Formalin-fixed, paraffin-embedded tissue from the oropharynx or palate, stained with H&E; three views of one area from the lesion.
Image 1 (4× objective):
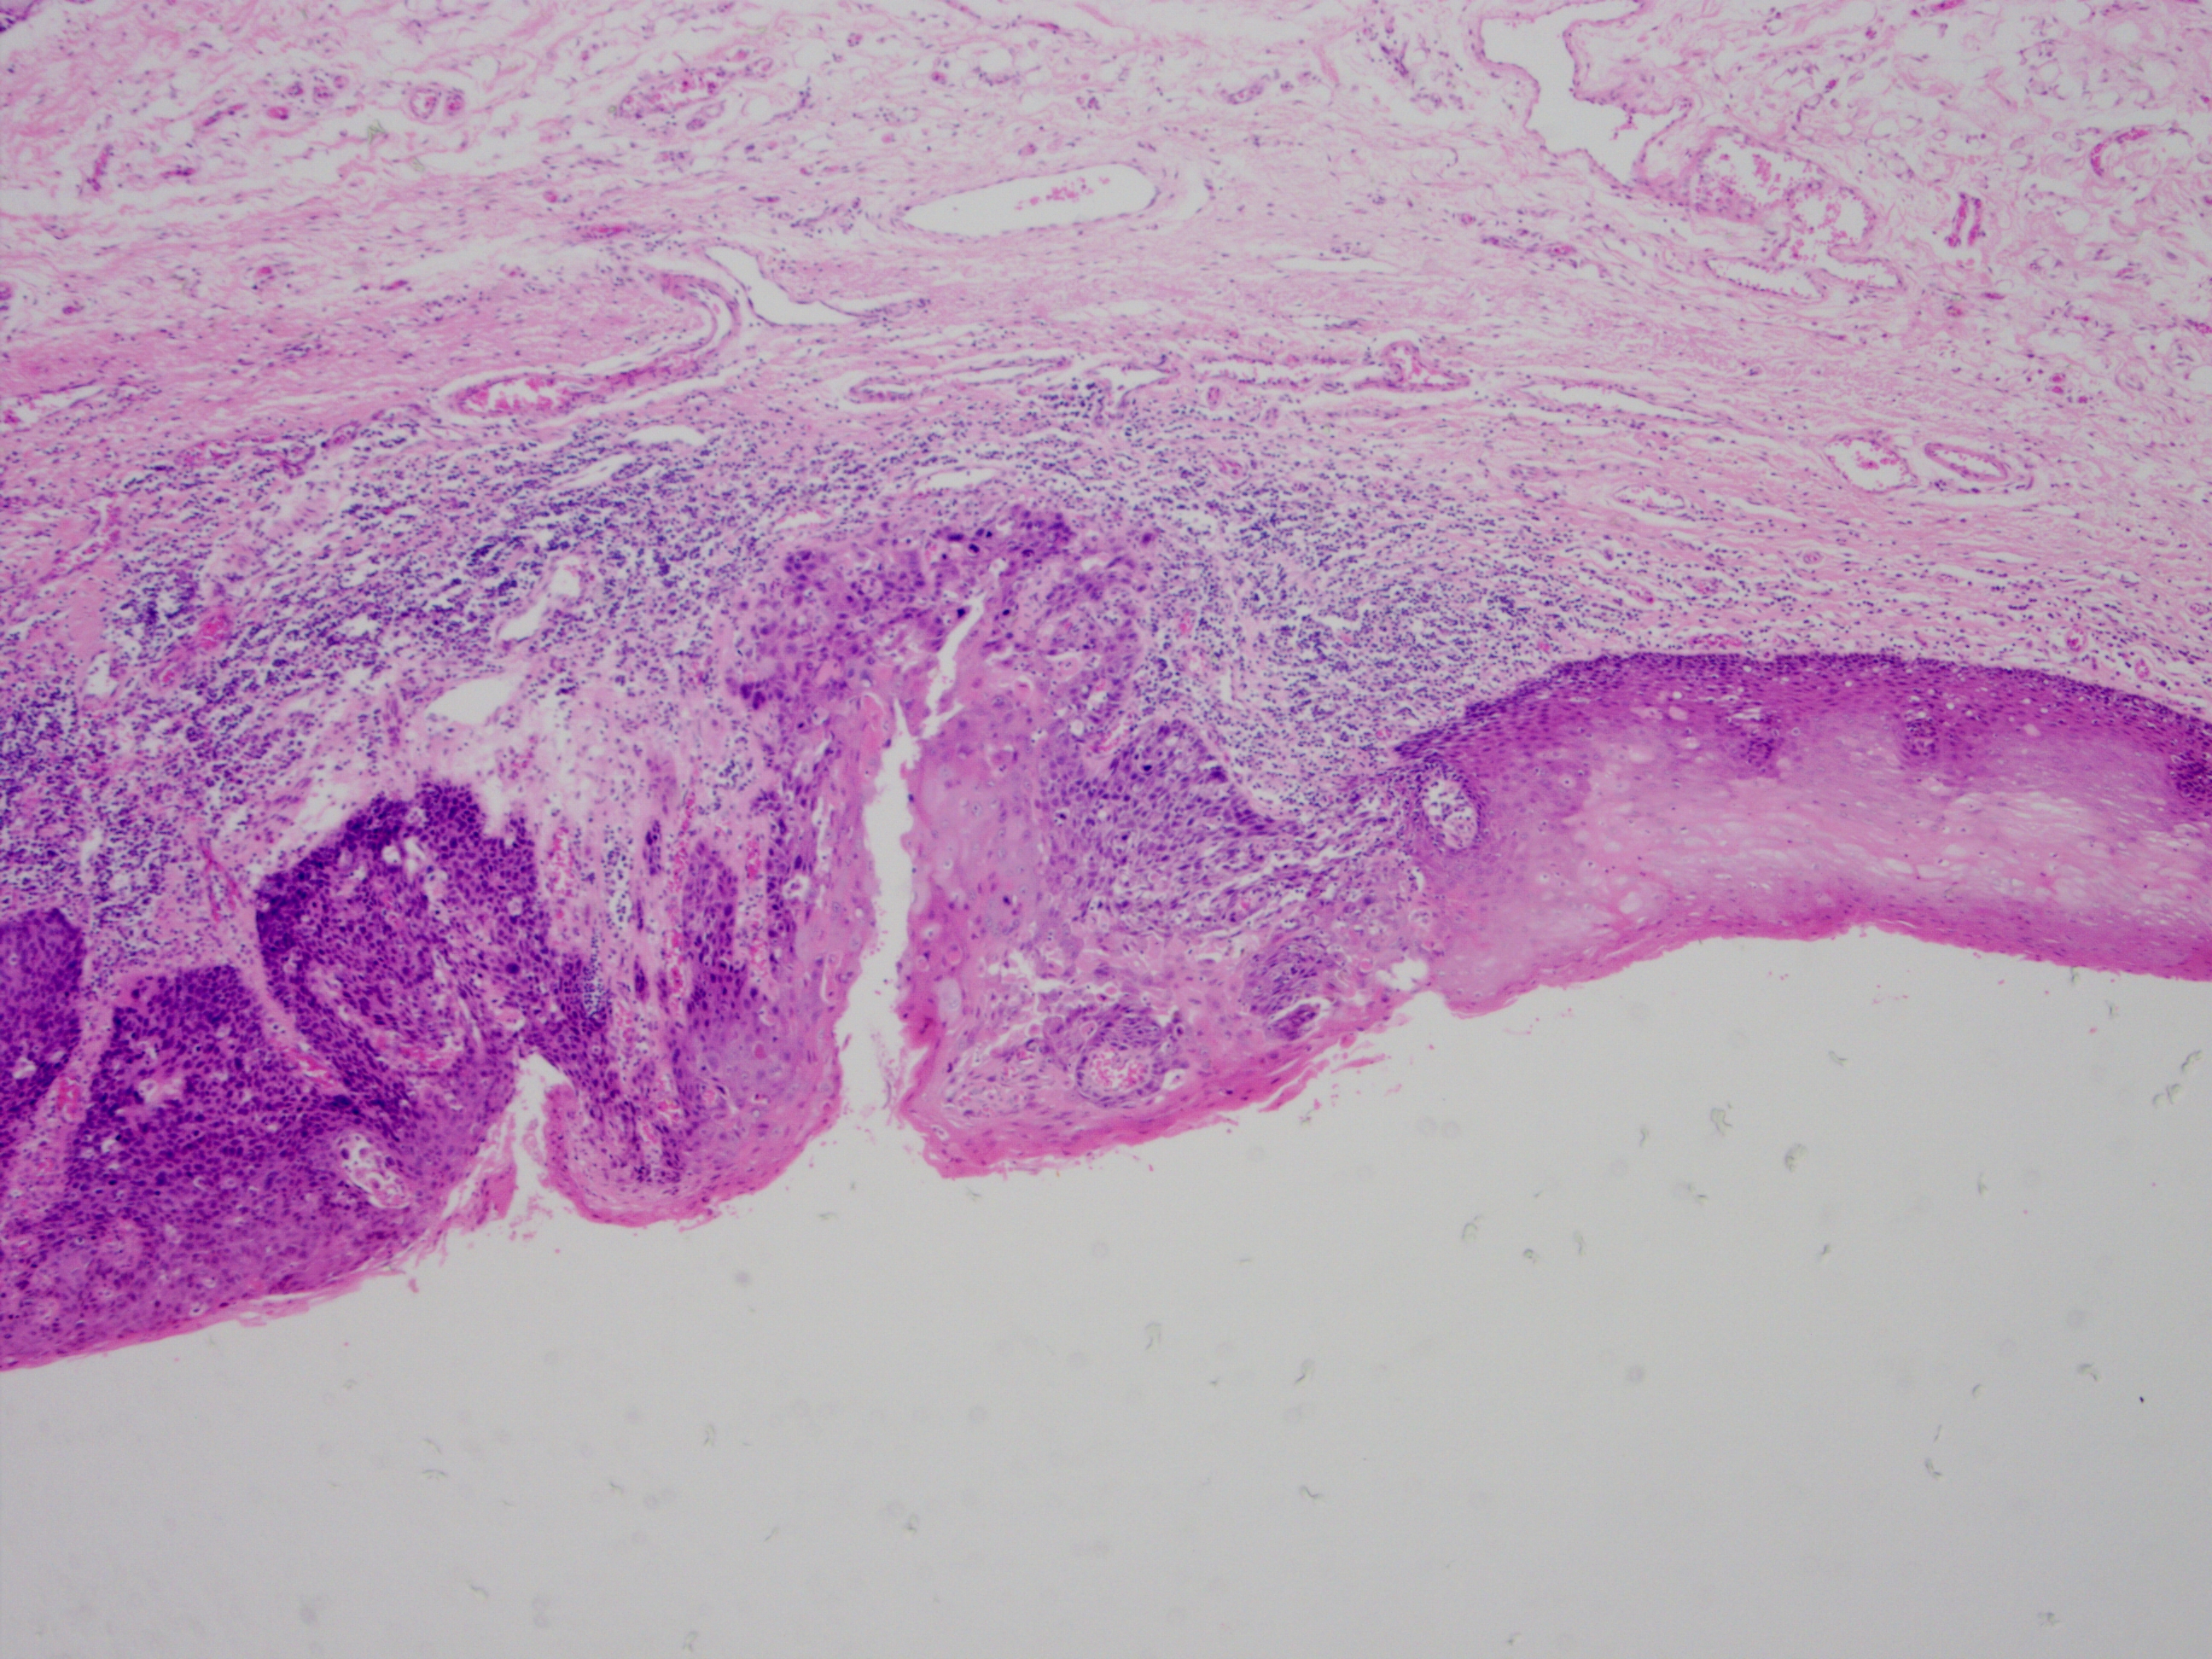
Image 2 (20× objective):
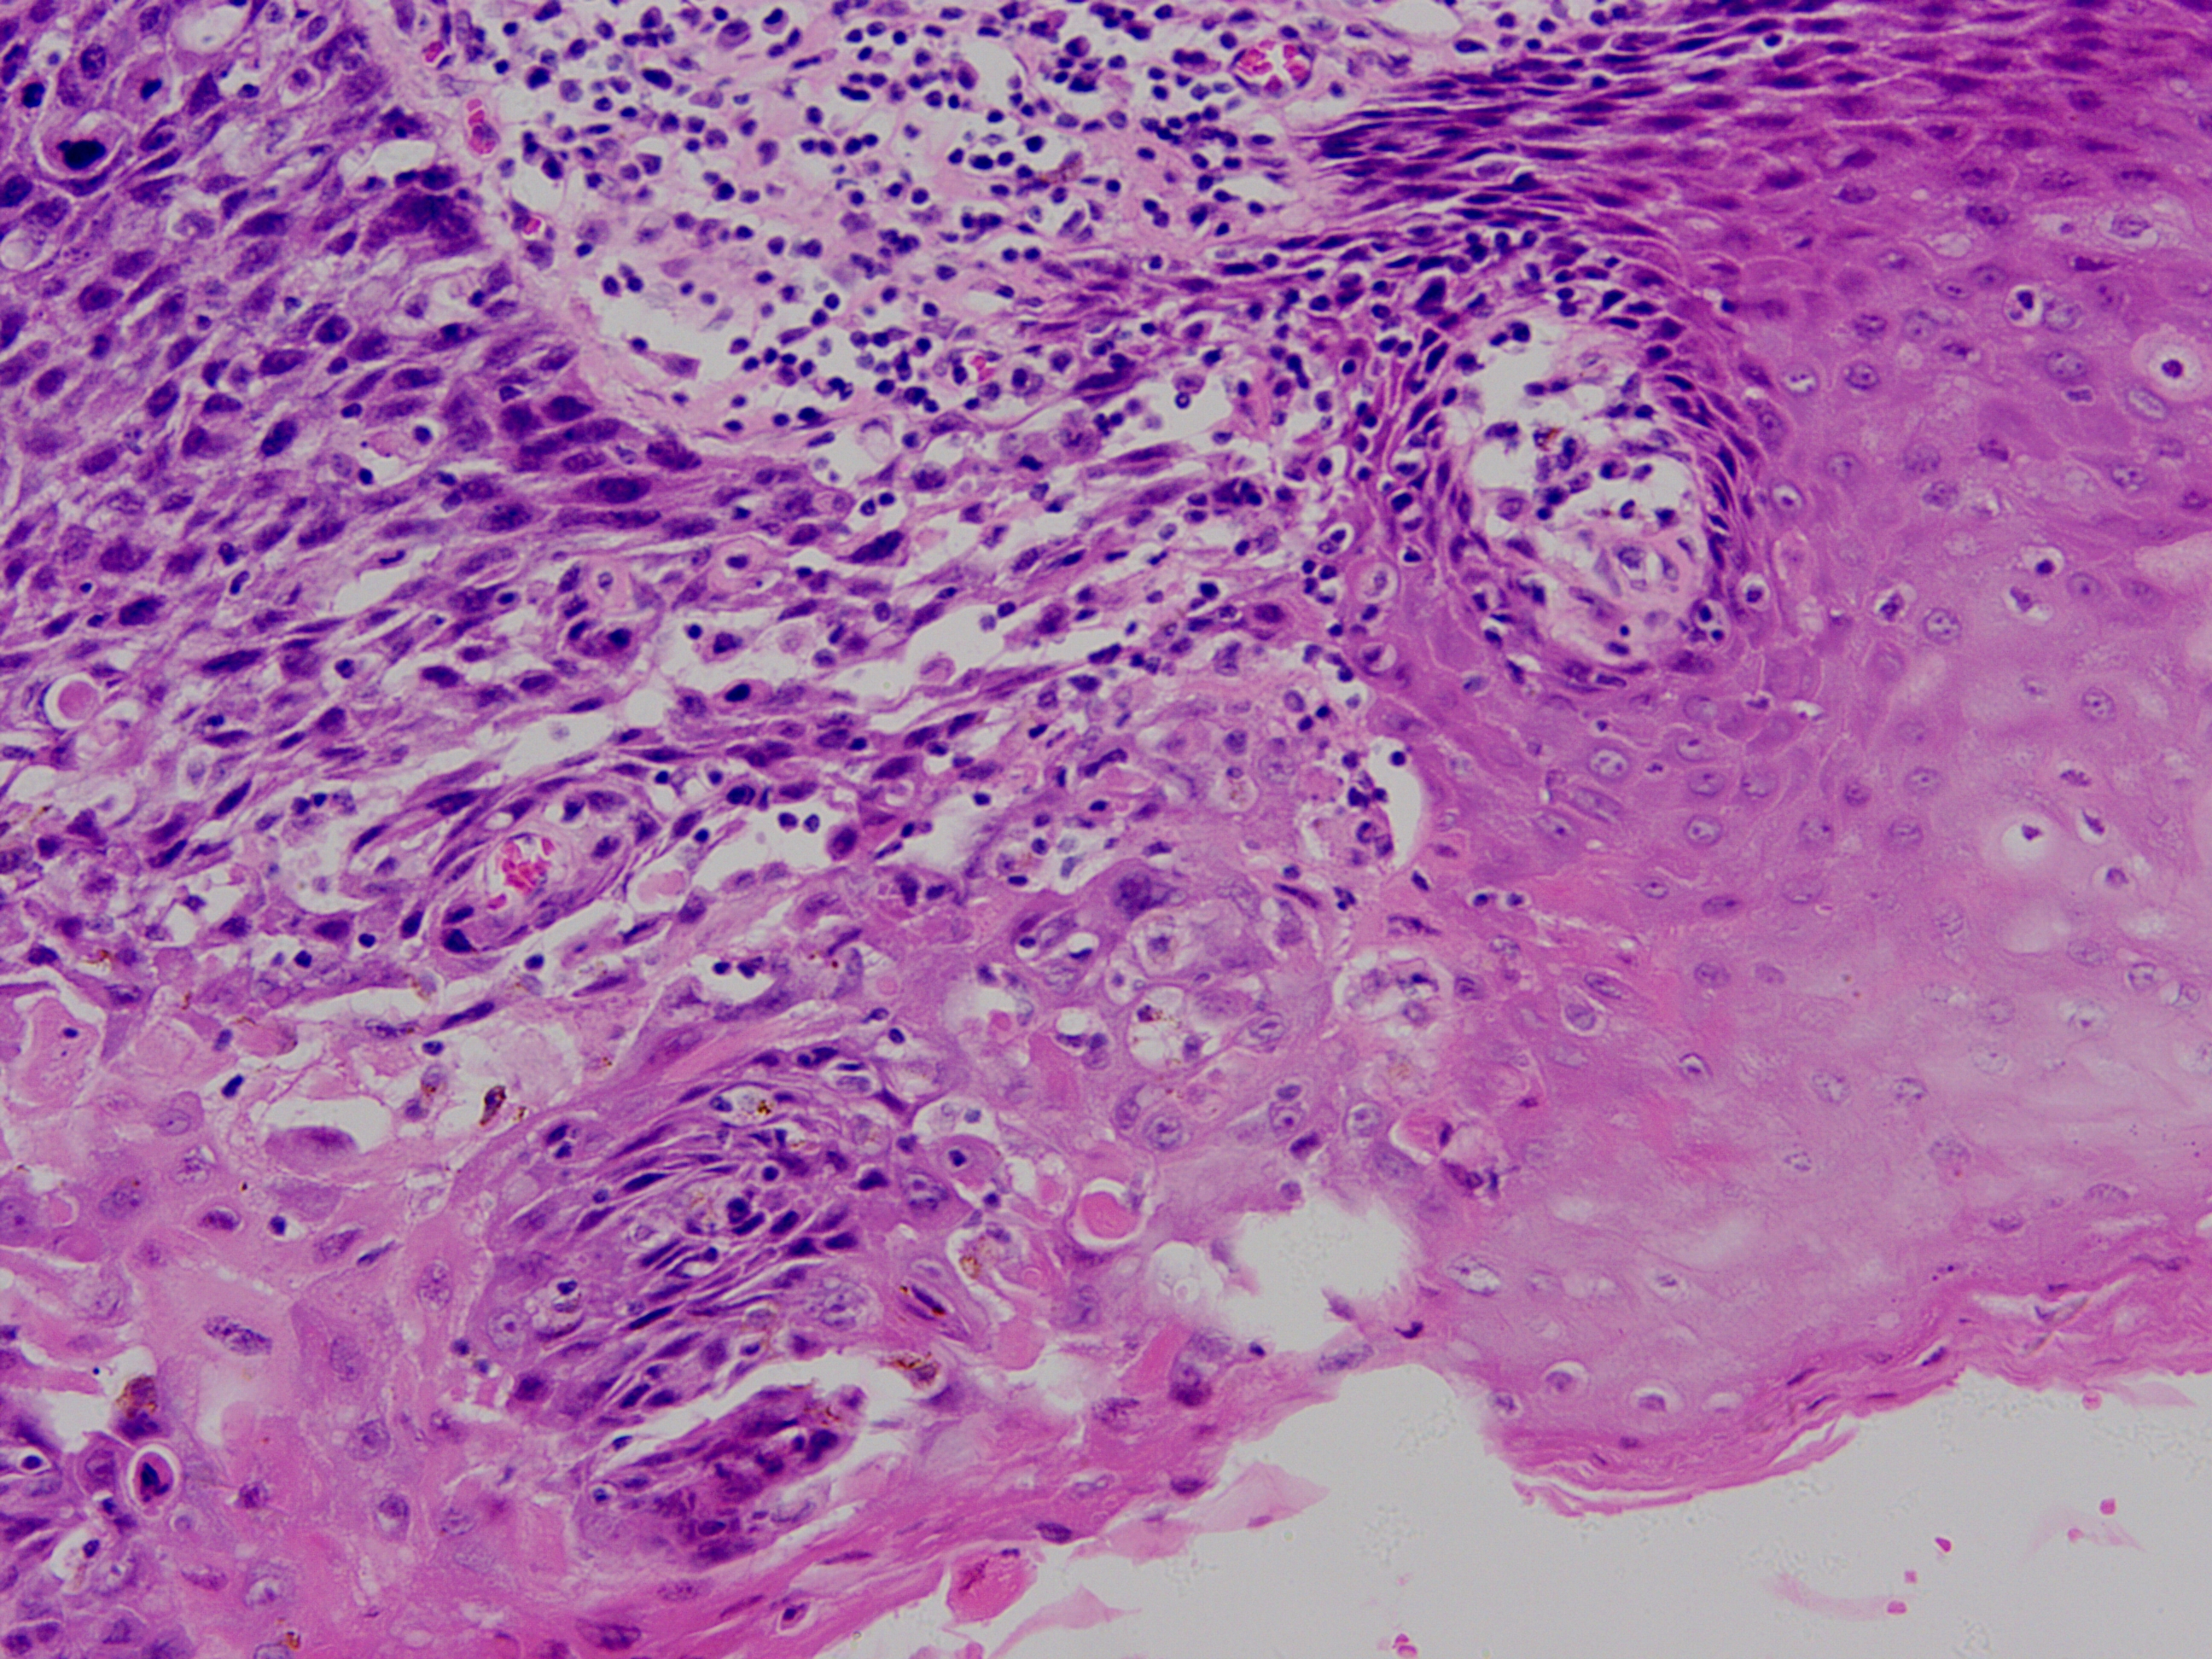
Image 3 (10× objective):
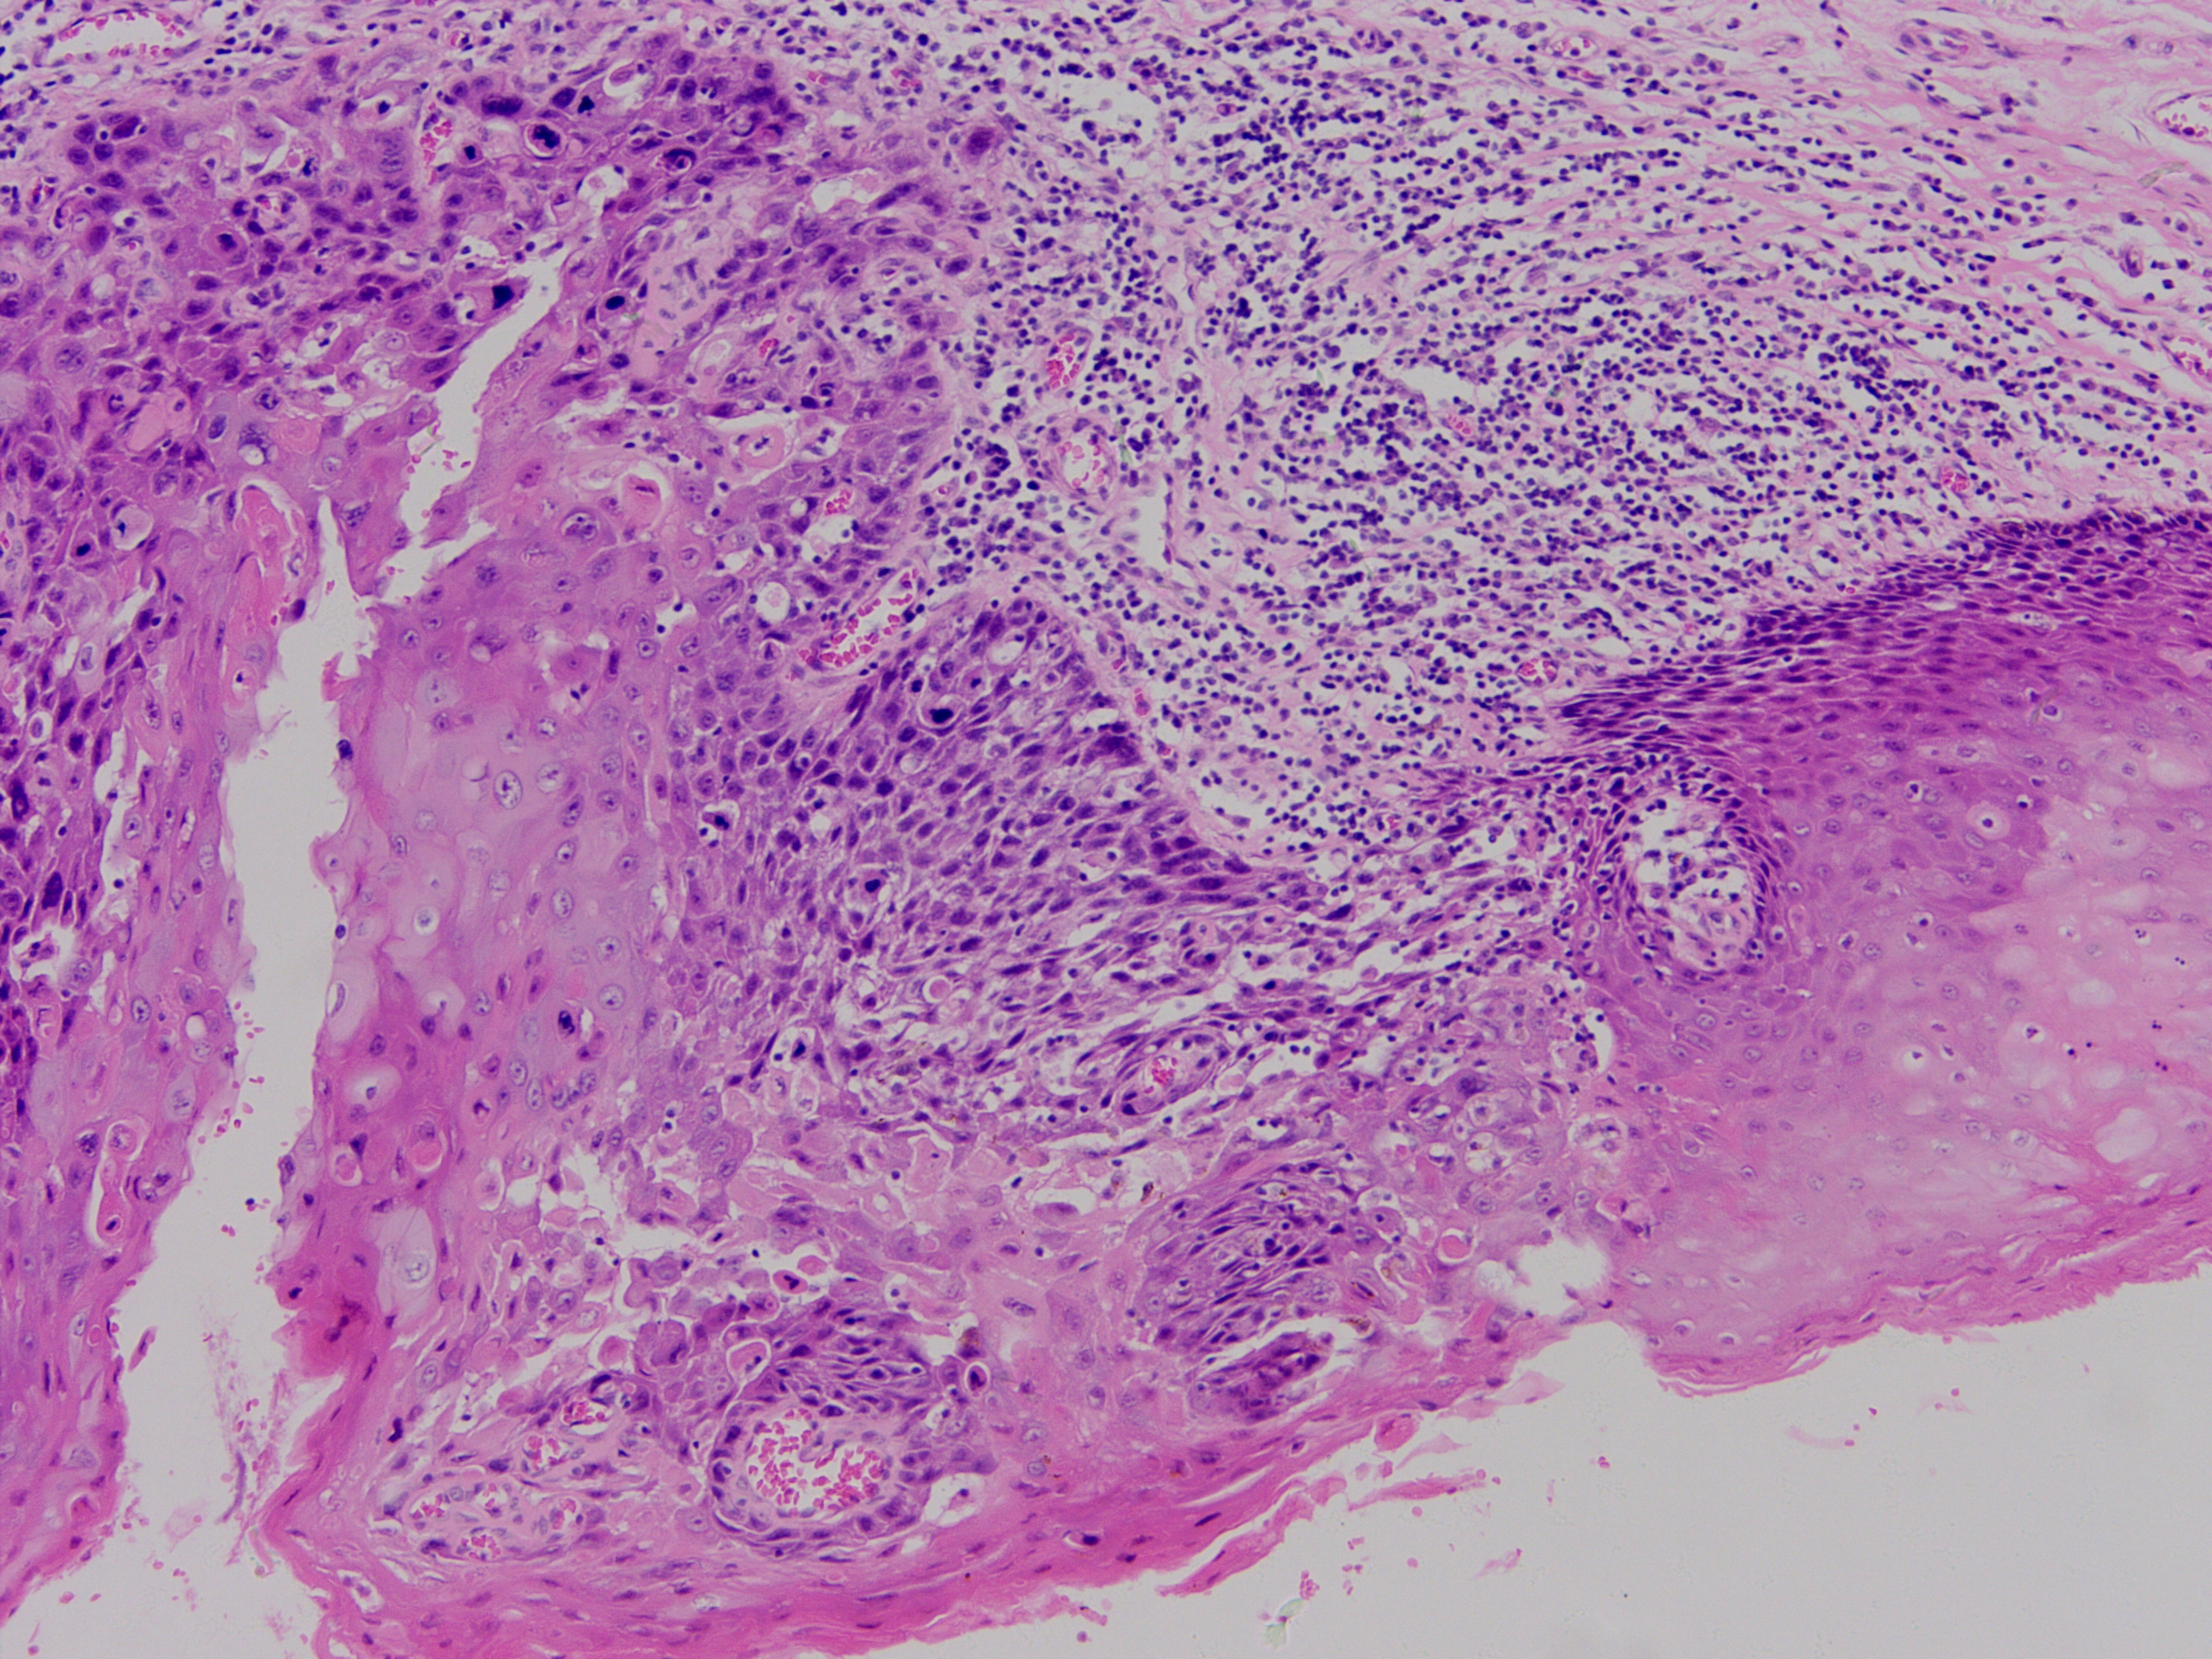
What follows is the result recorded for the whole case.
Pathology gave a diagnosis of well differentiated squamous cell carcinoma (G1).